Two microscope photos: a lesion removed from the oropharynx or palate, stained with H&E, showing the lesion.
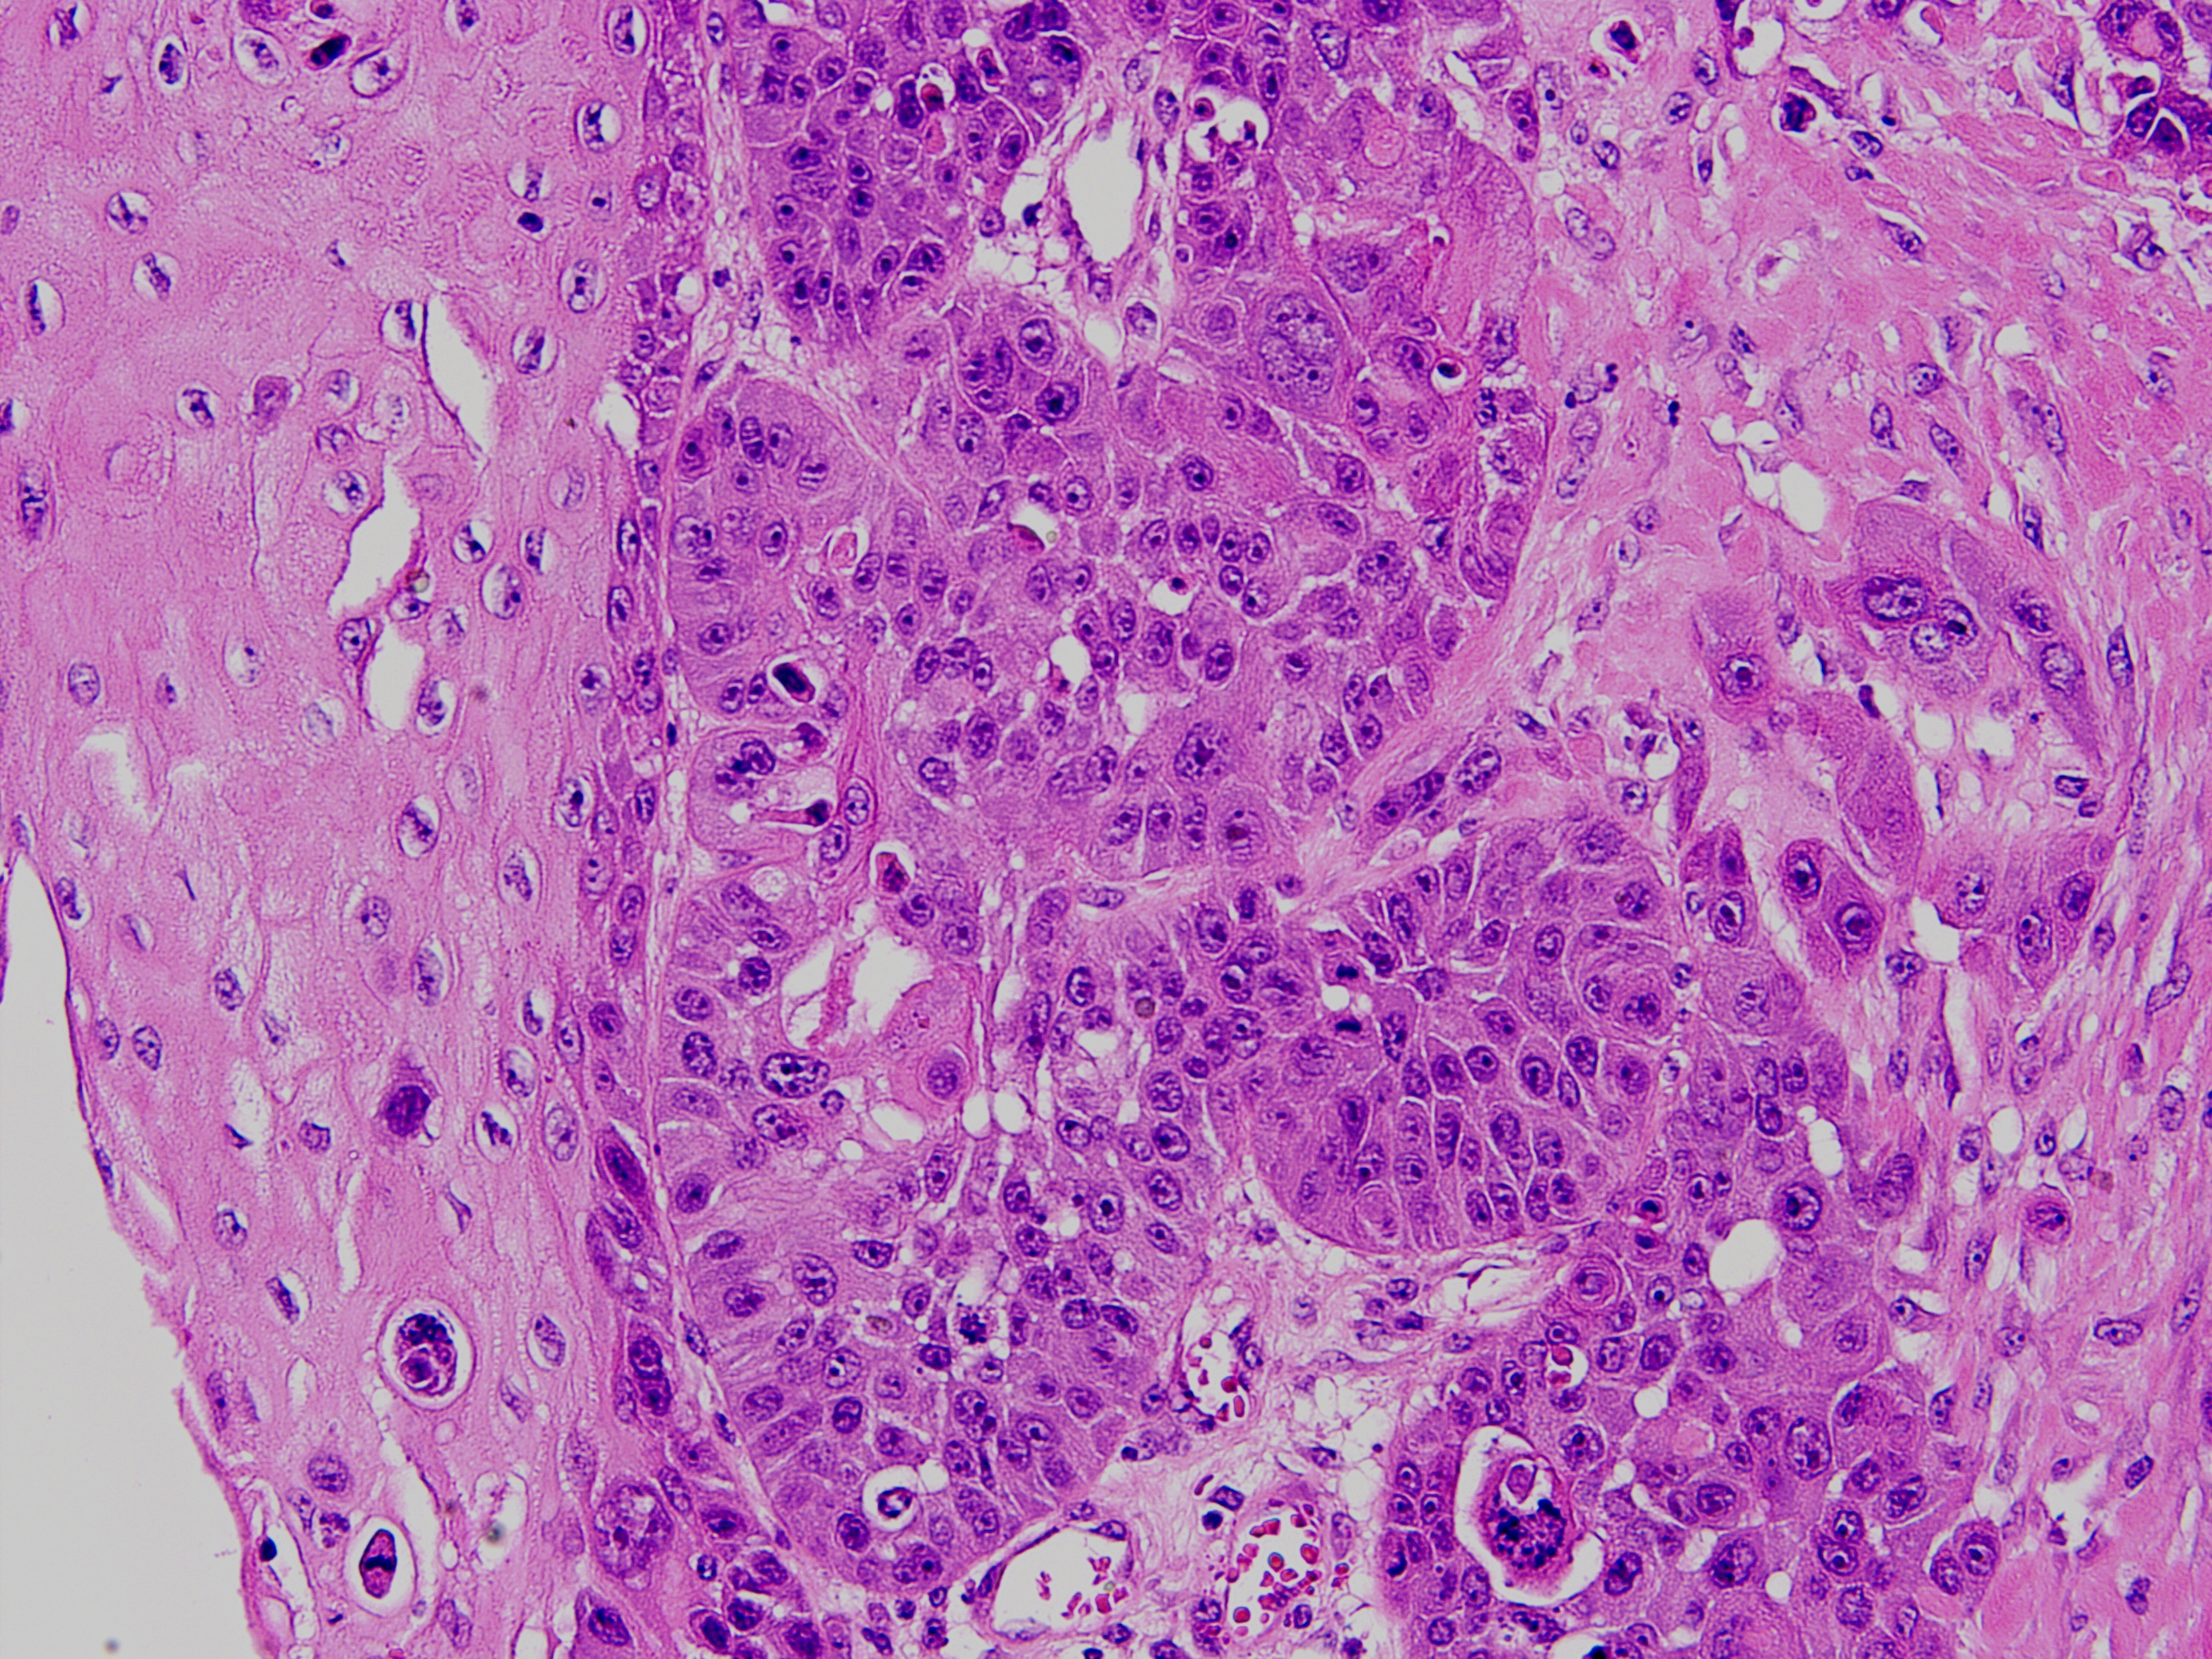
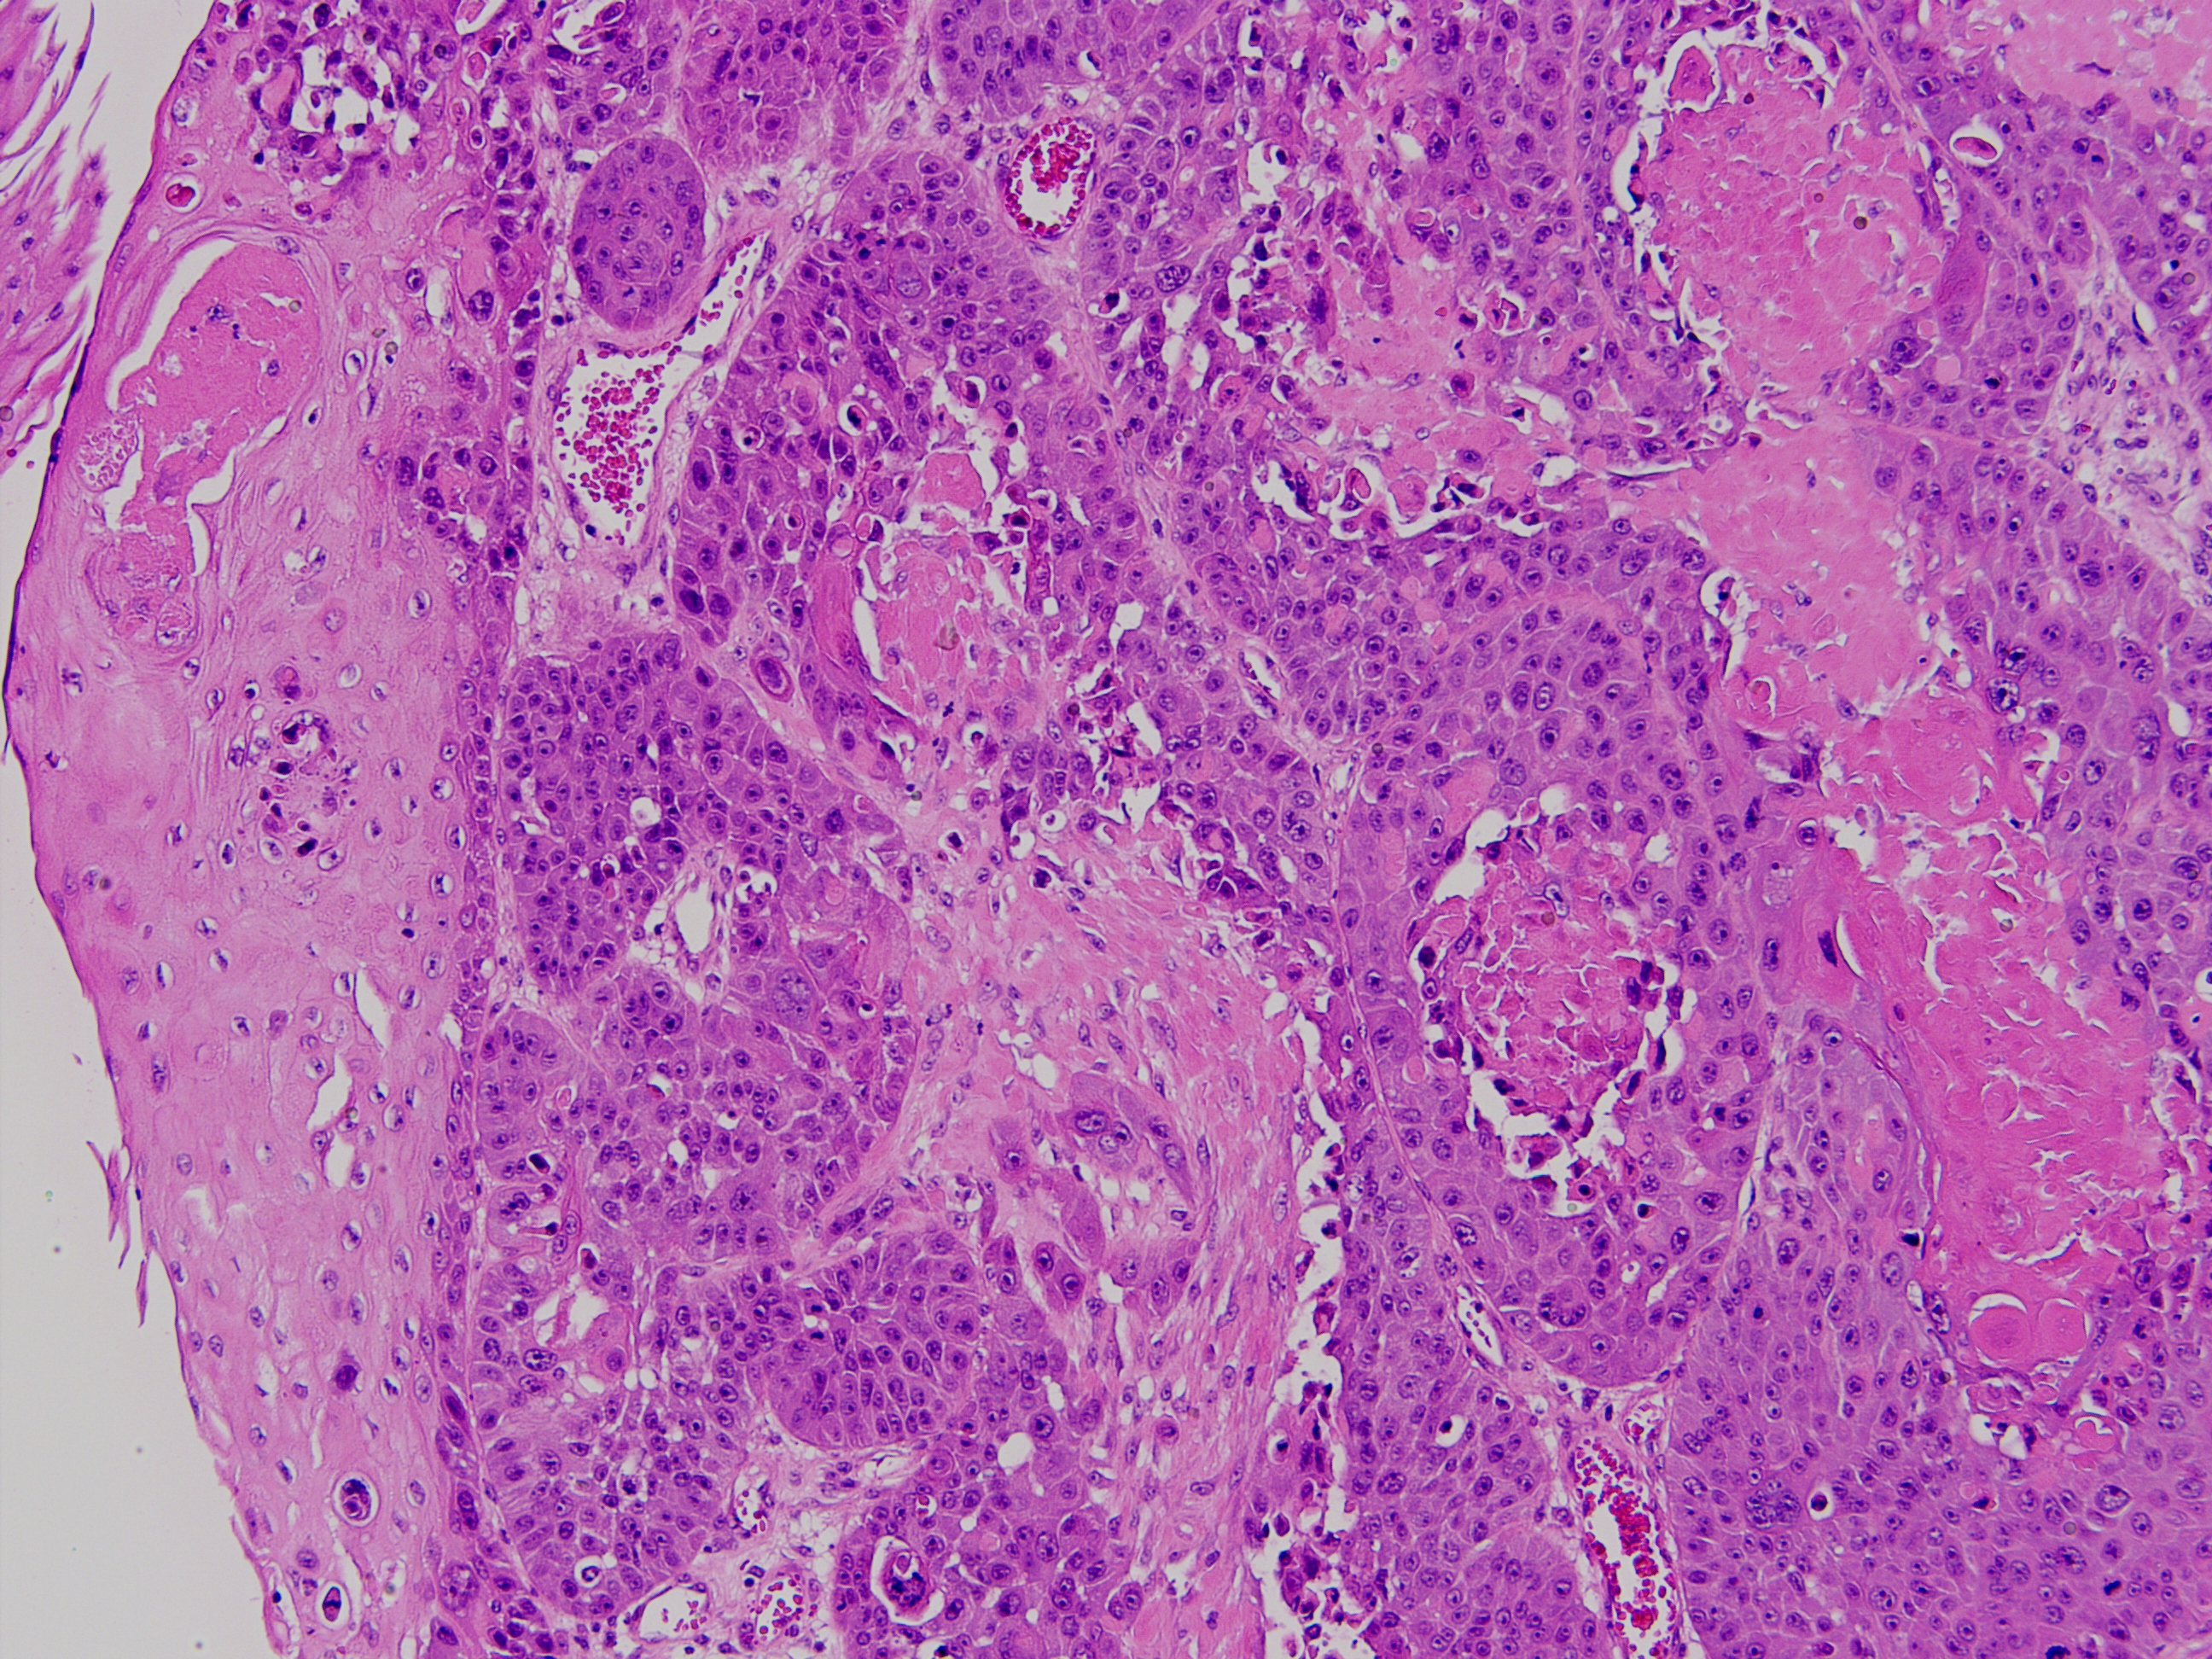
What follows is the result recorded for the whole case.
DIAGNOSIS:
Moderately differentiated squamous cell carcinoma (G2).